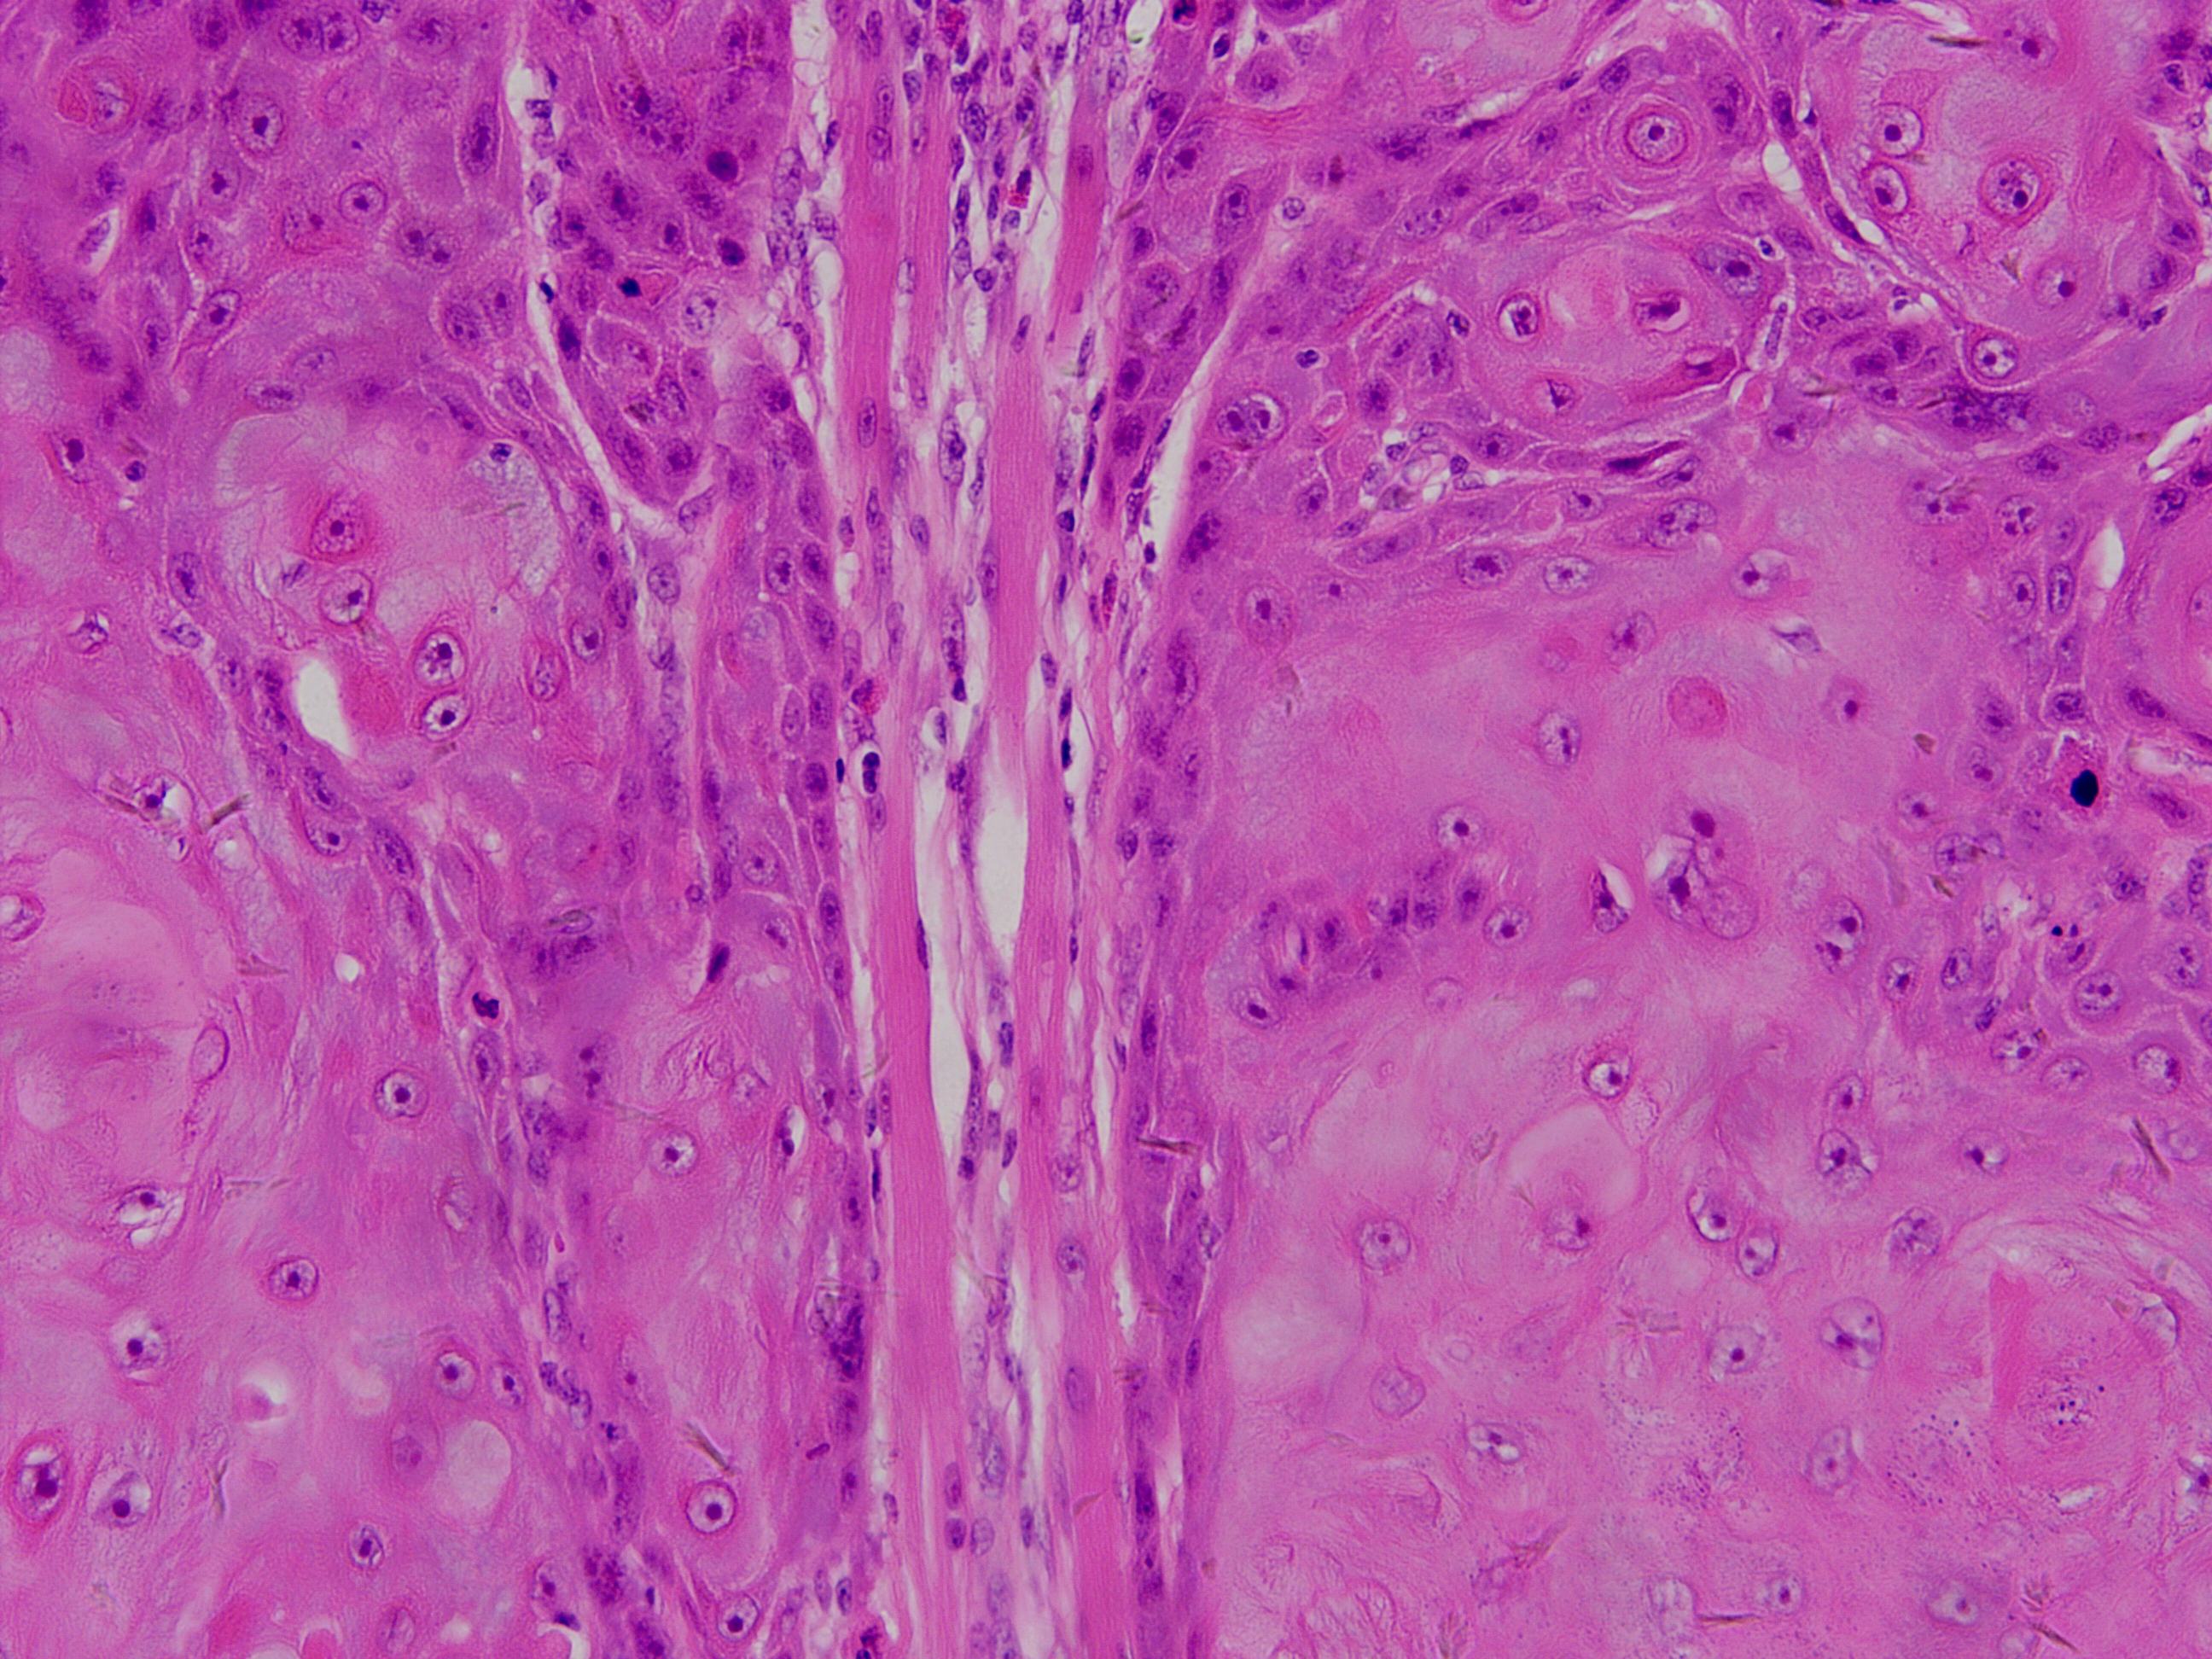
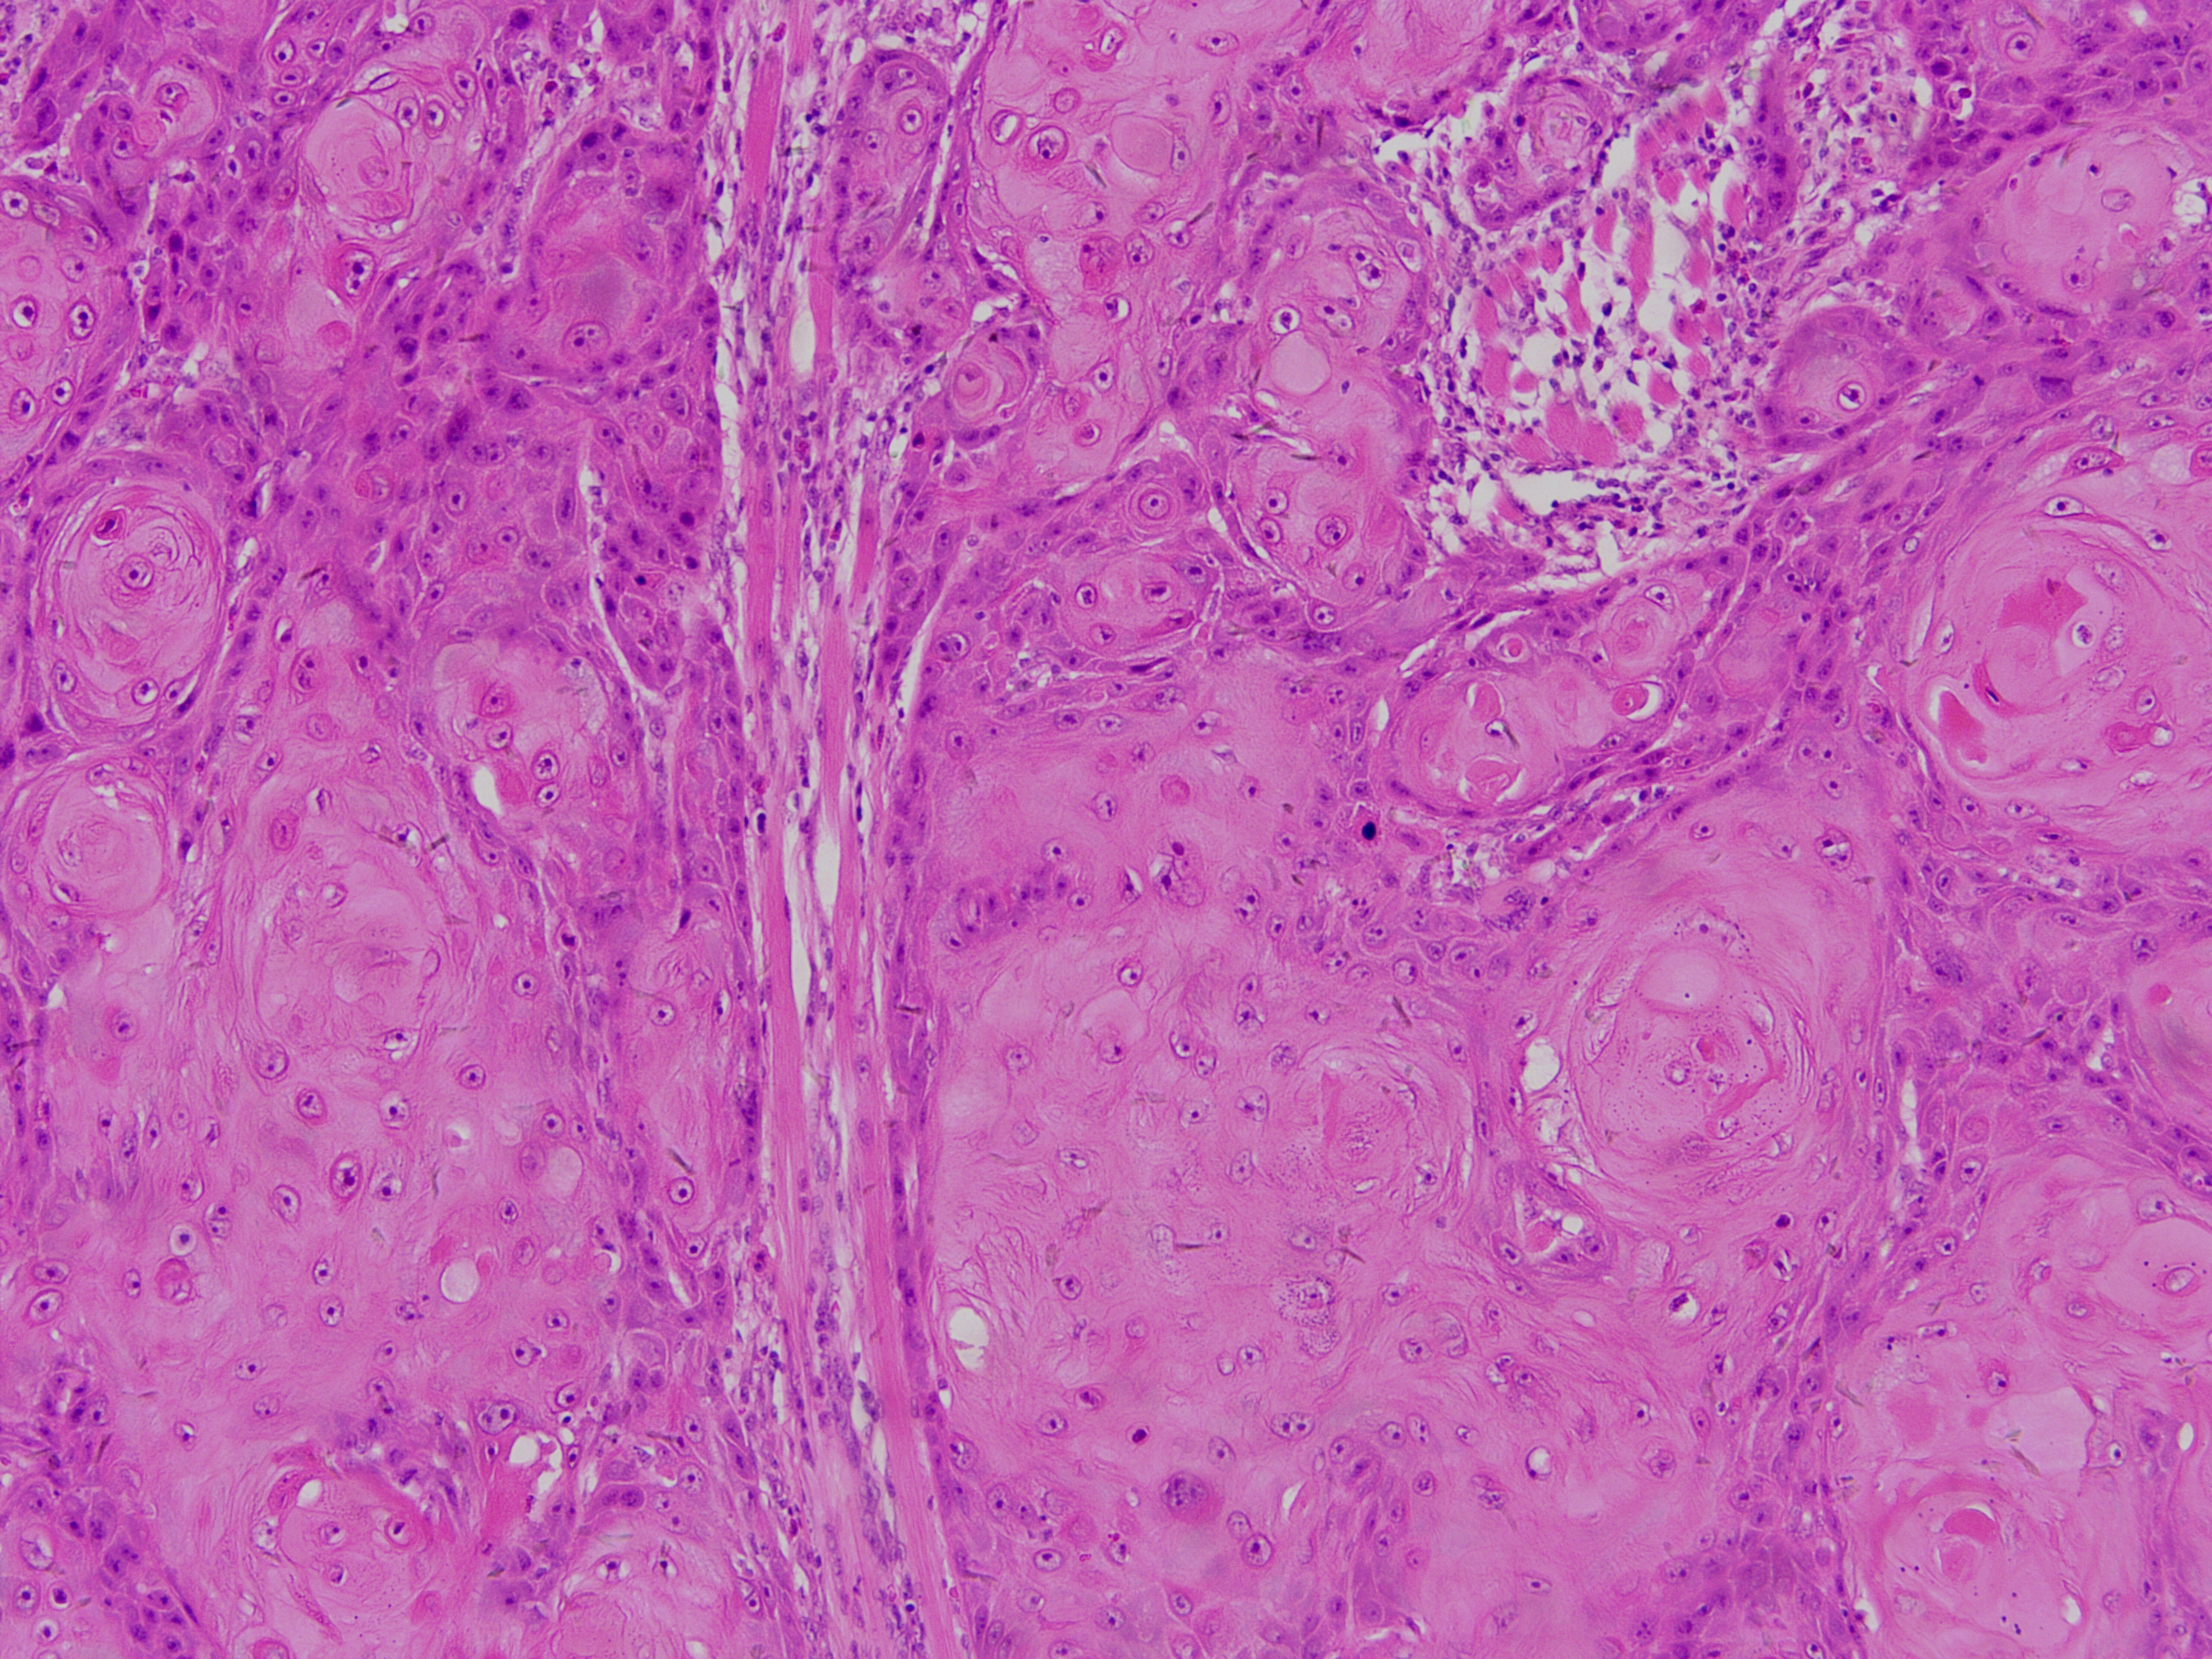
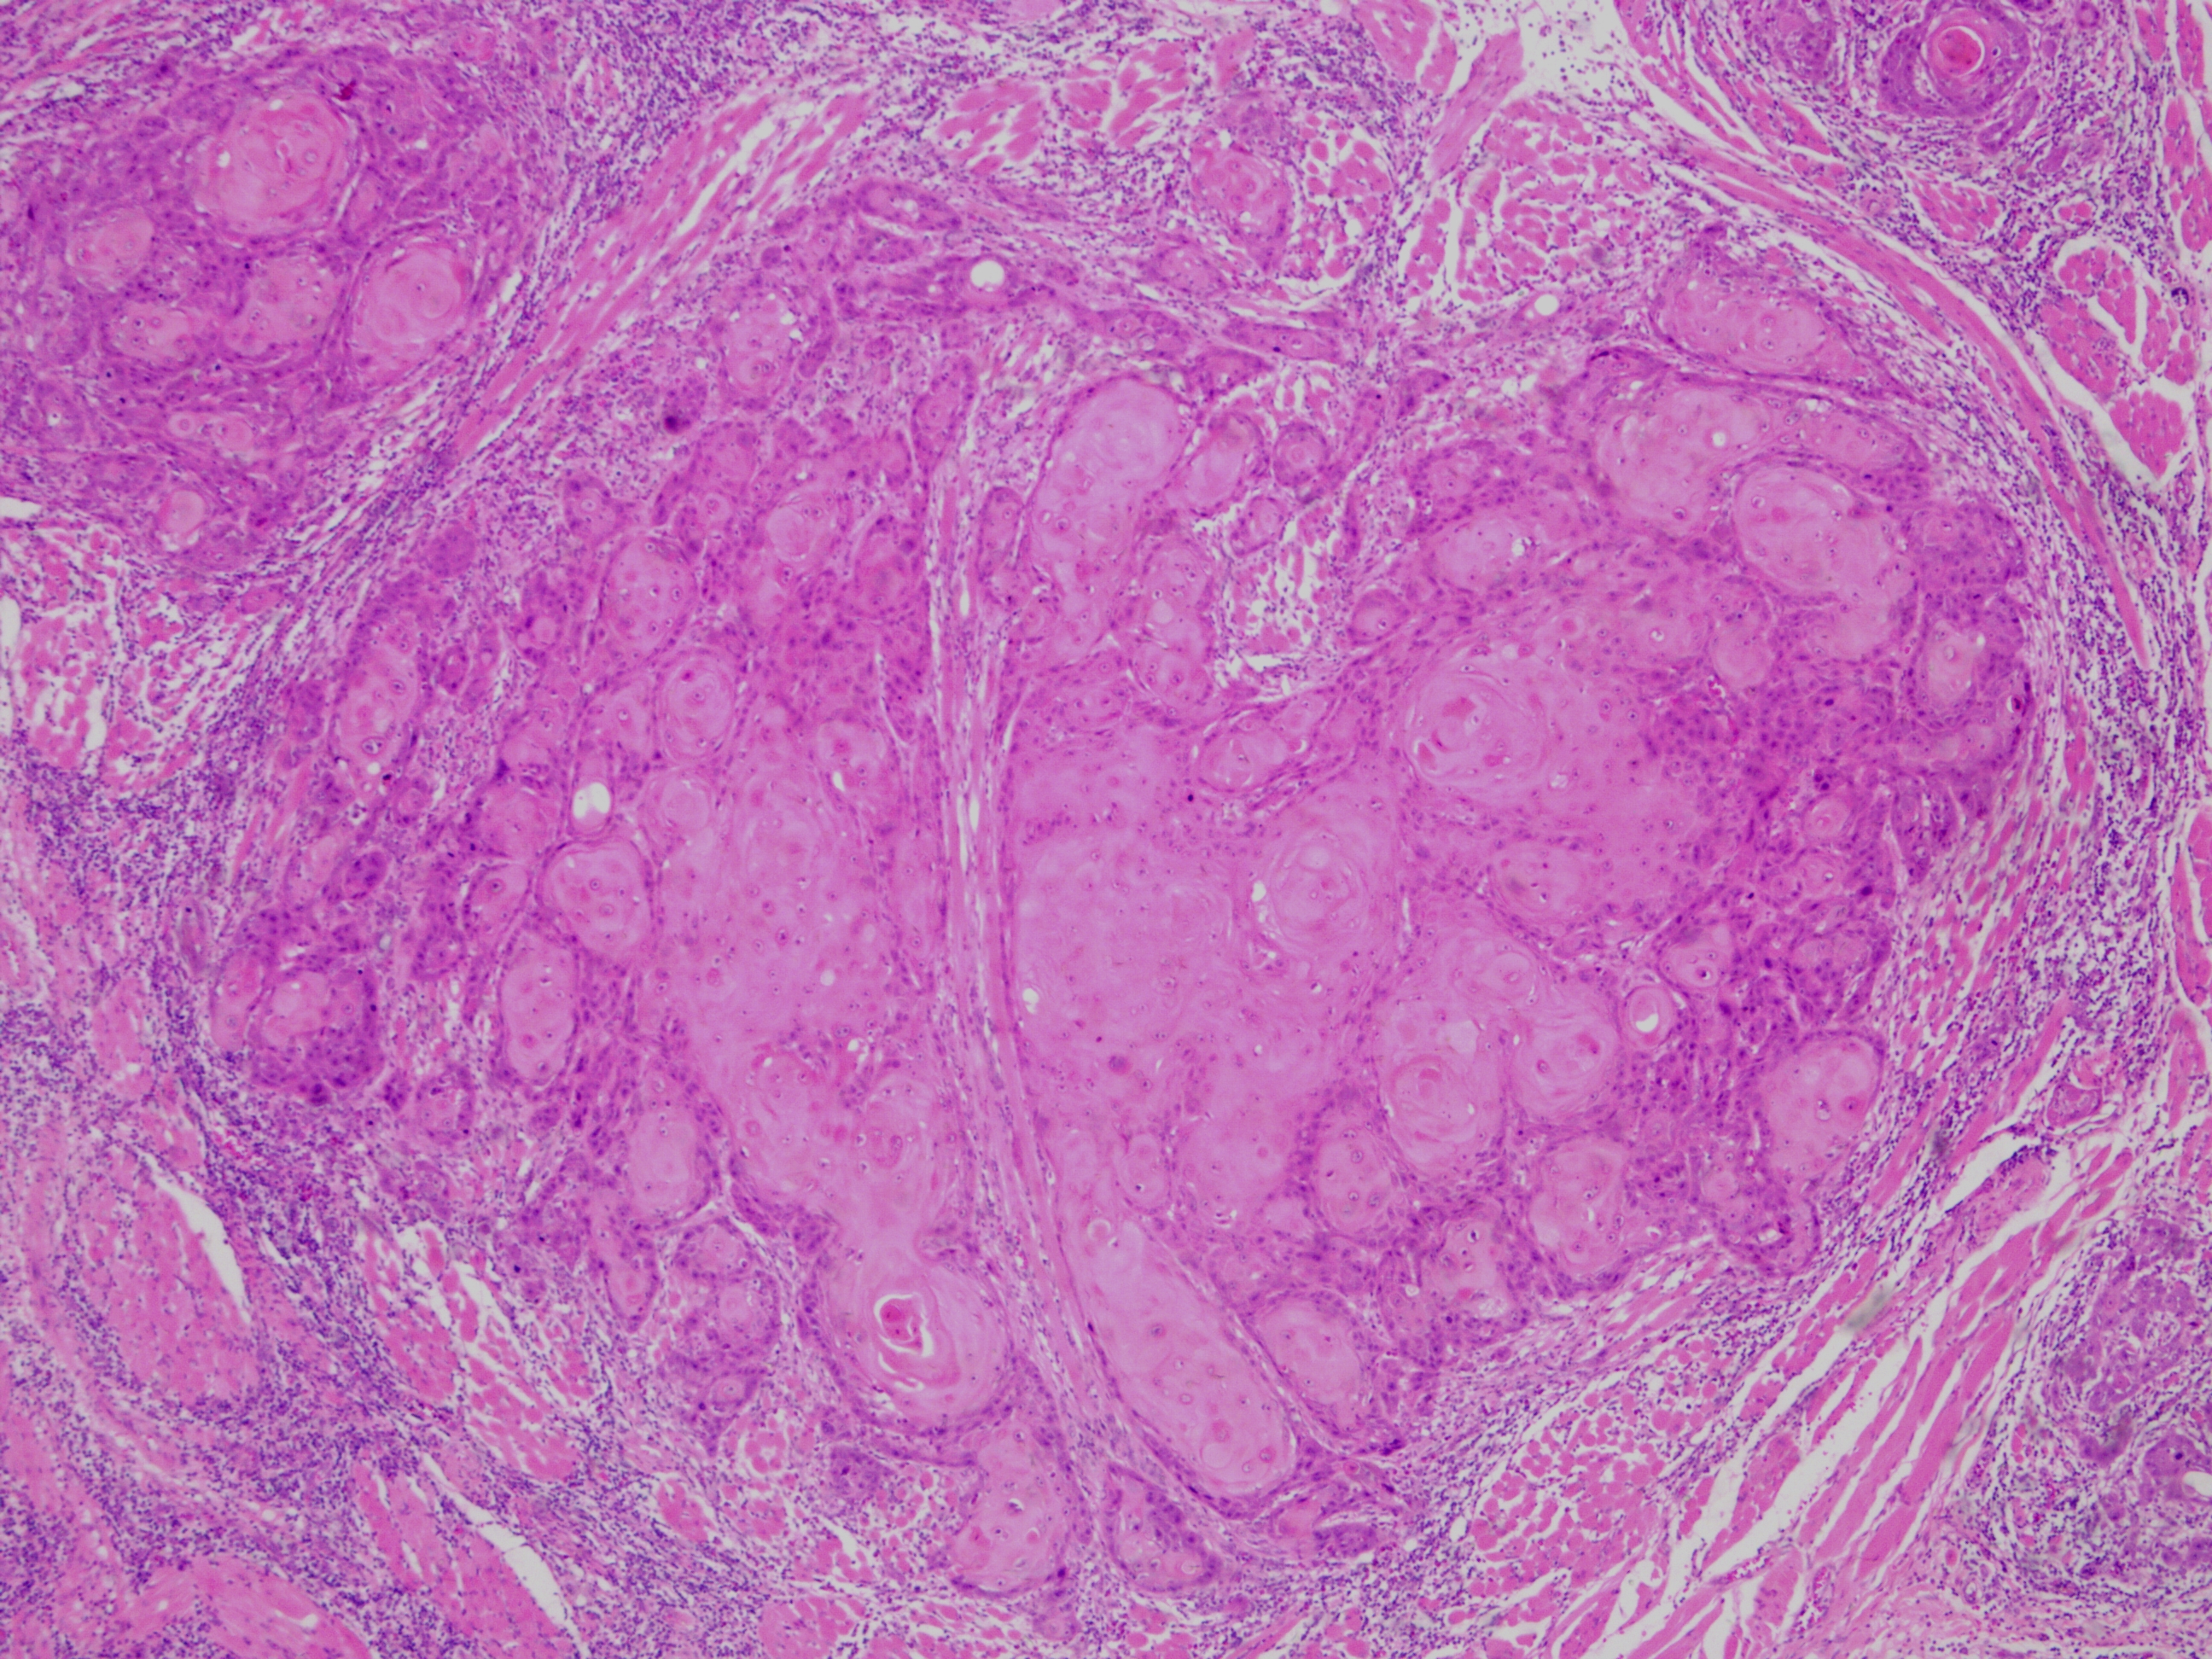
H&E section from the tongue showing the central part of the tumor at total magnifications of 200×, 100× and 40×, in that order.
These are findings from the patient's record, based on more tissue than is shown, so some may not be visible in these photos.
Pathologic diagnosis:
Squamous cell carcinoma (SCC), well differentiated.
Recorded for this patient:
Recorded findings include regional lymph node metastasis. There is no record of perineural invasion or vascular invasion. The record gives the surgical margin as clear of tumor.